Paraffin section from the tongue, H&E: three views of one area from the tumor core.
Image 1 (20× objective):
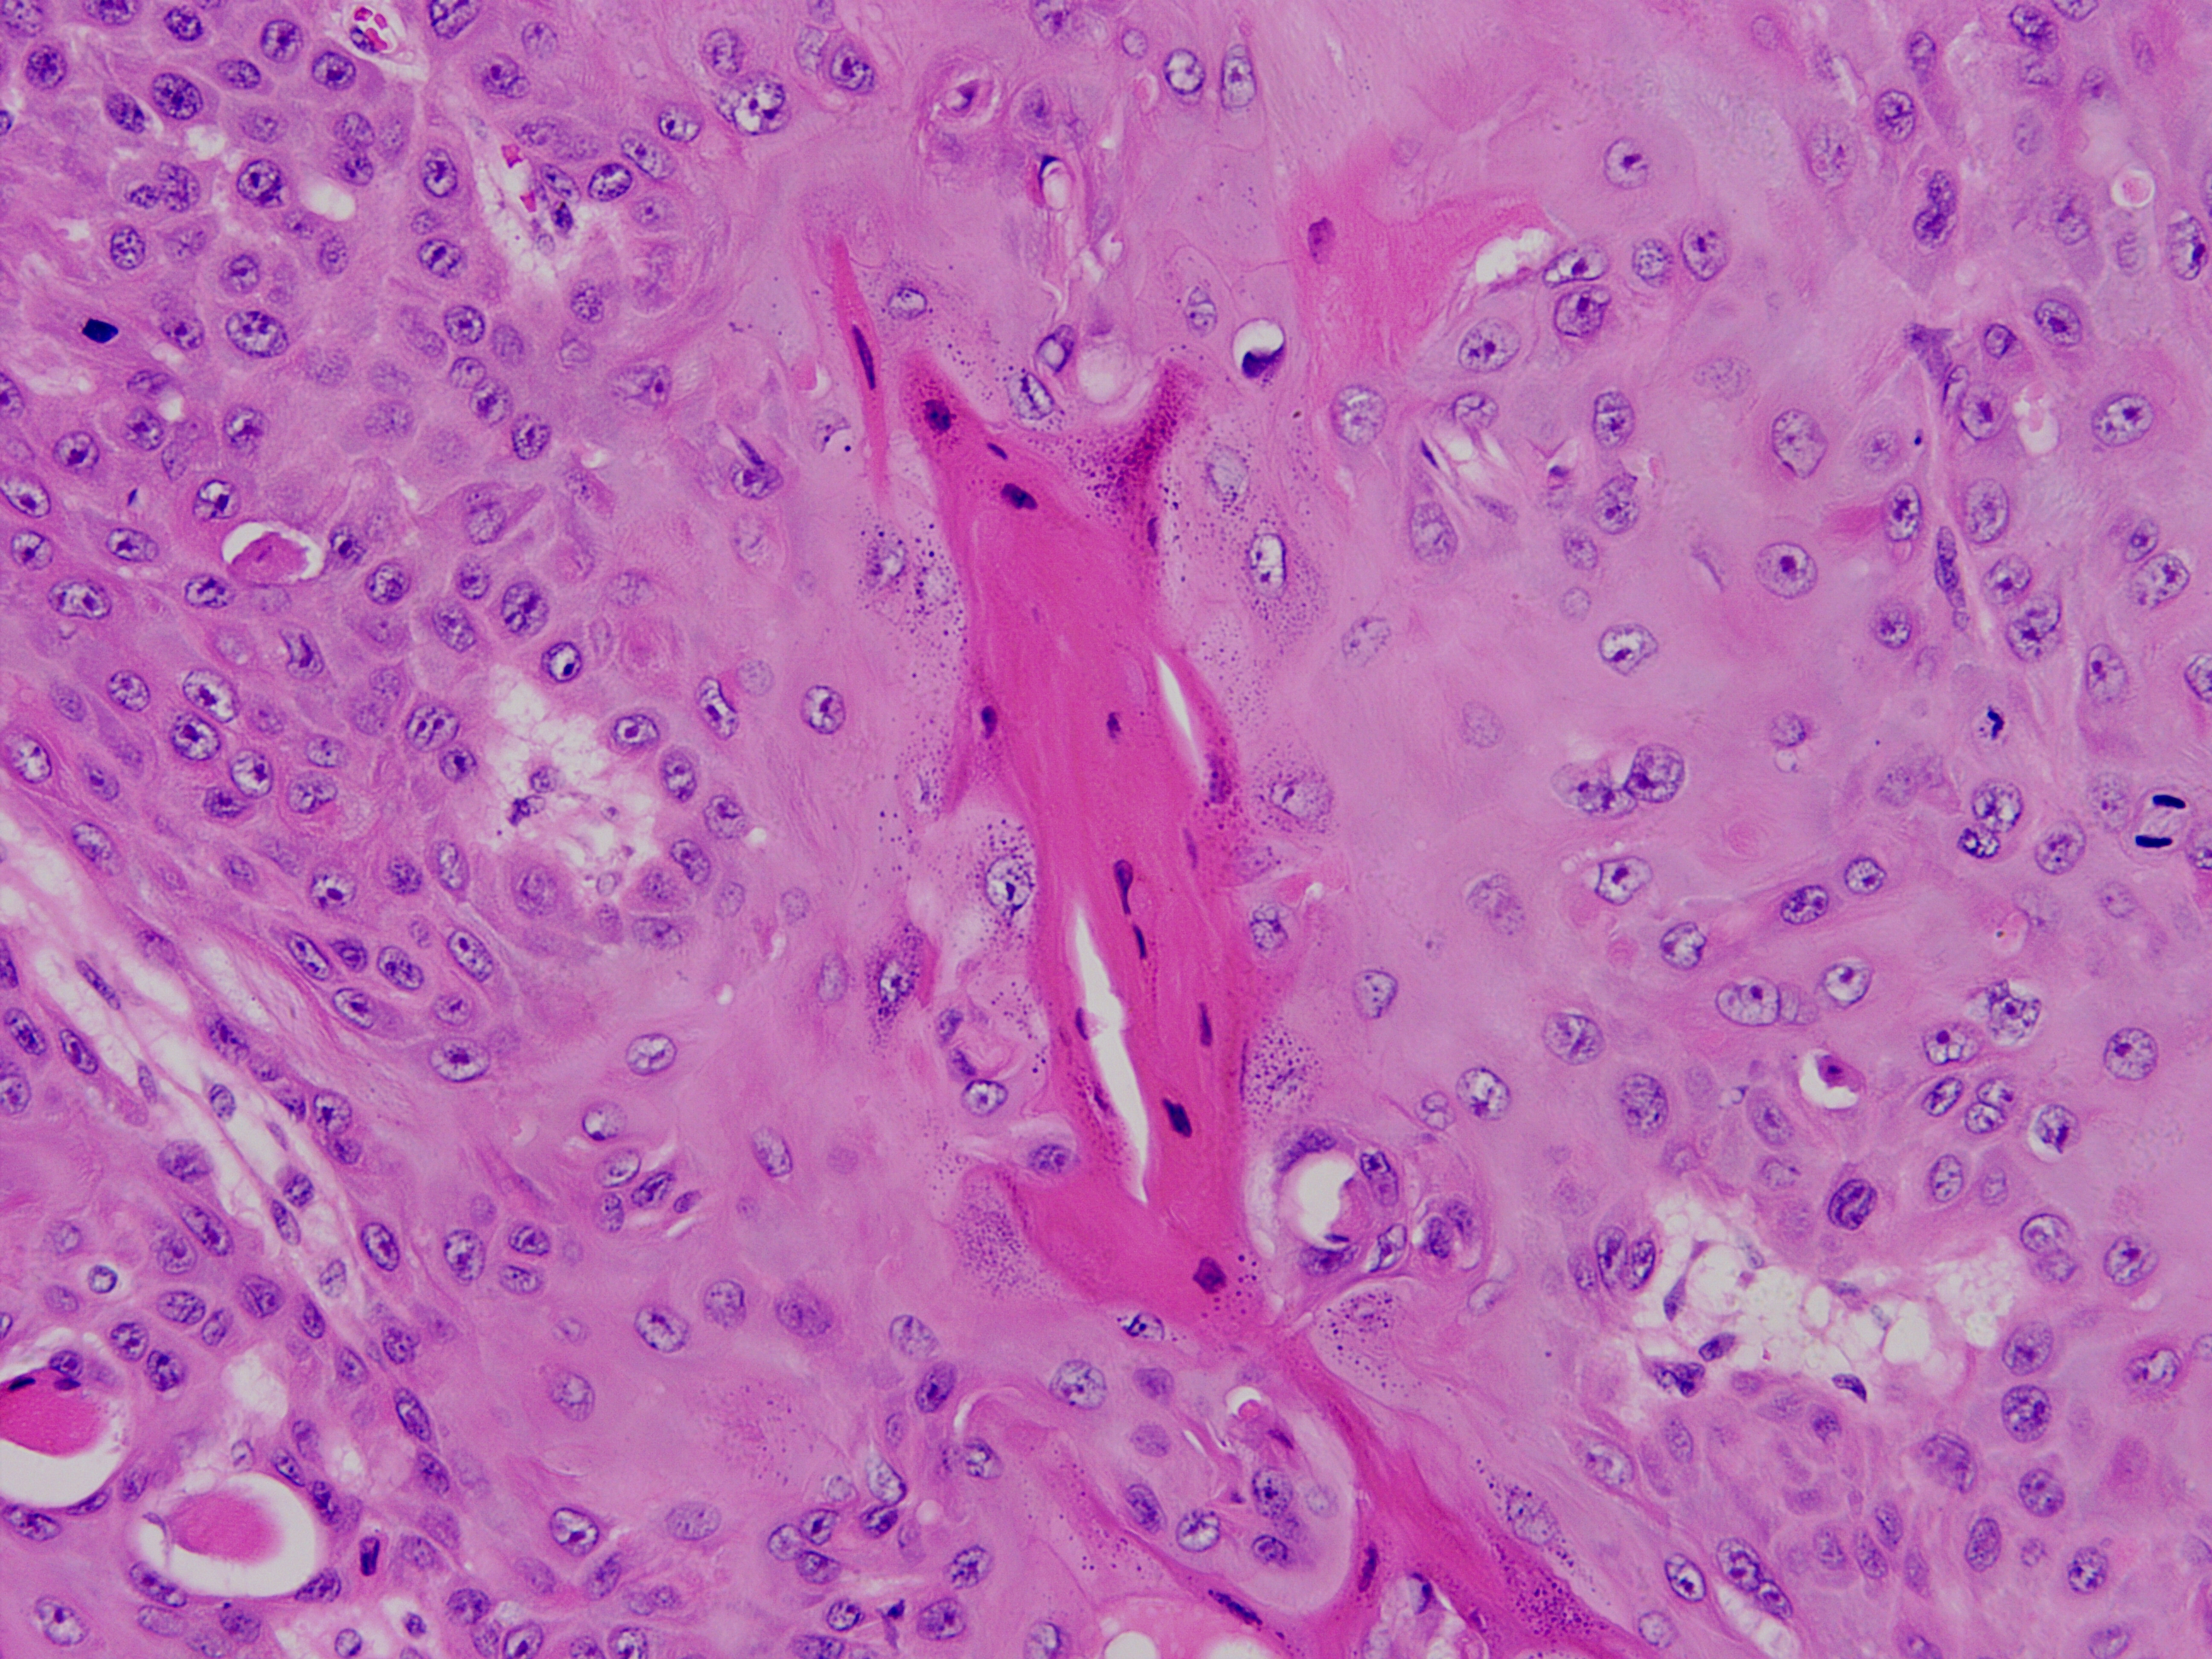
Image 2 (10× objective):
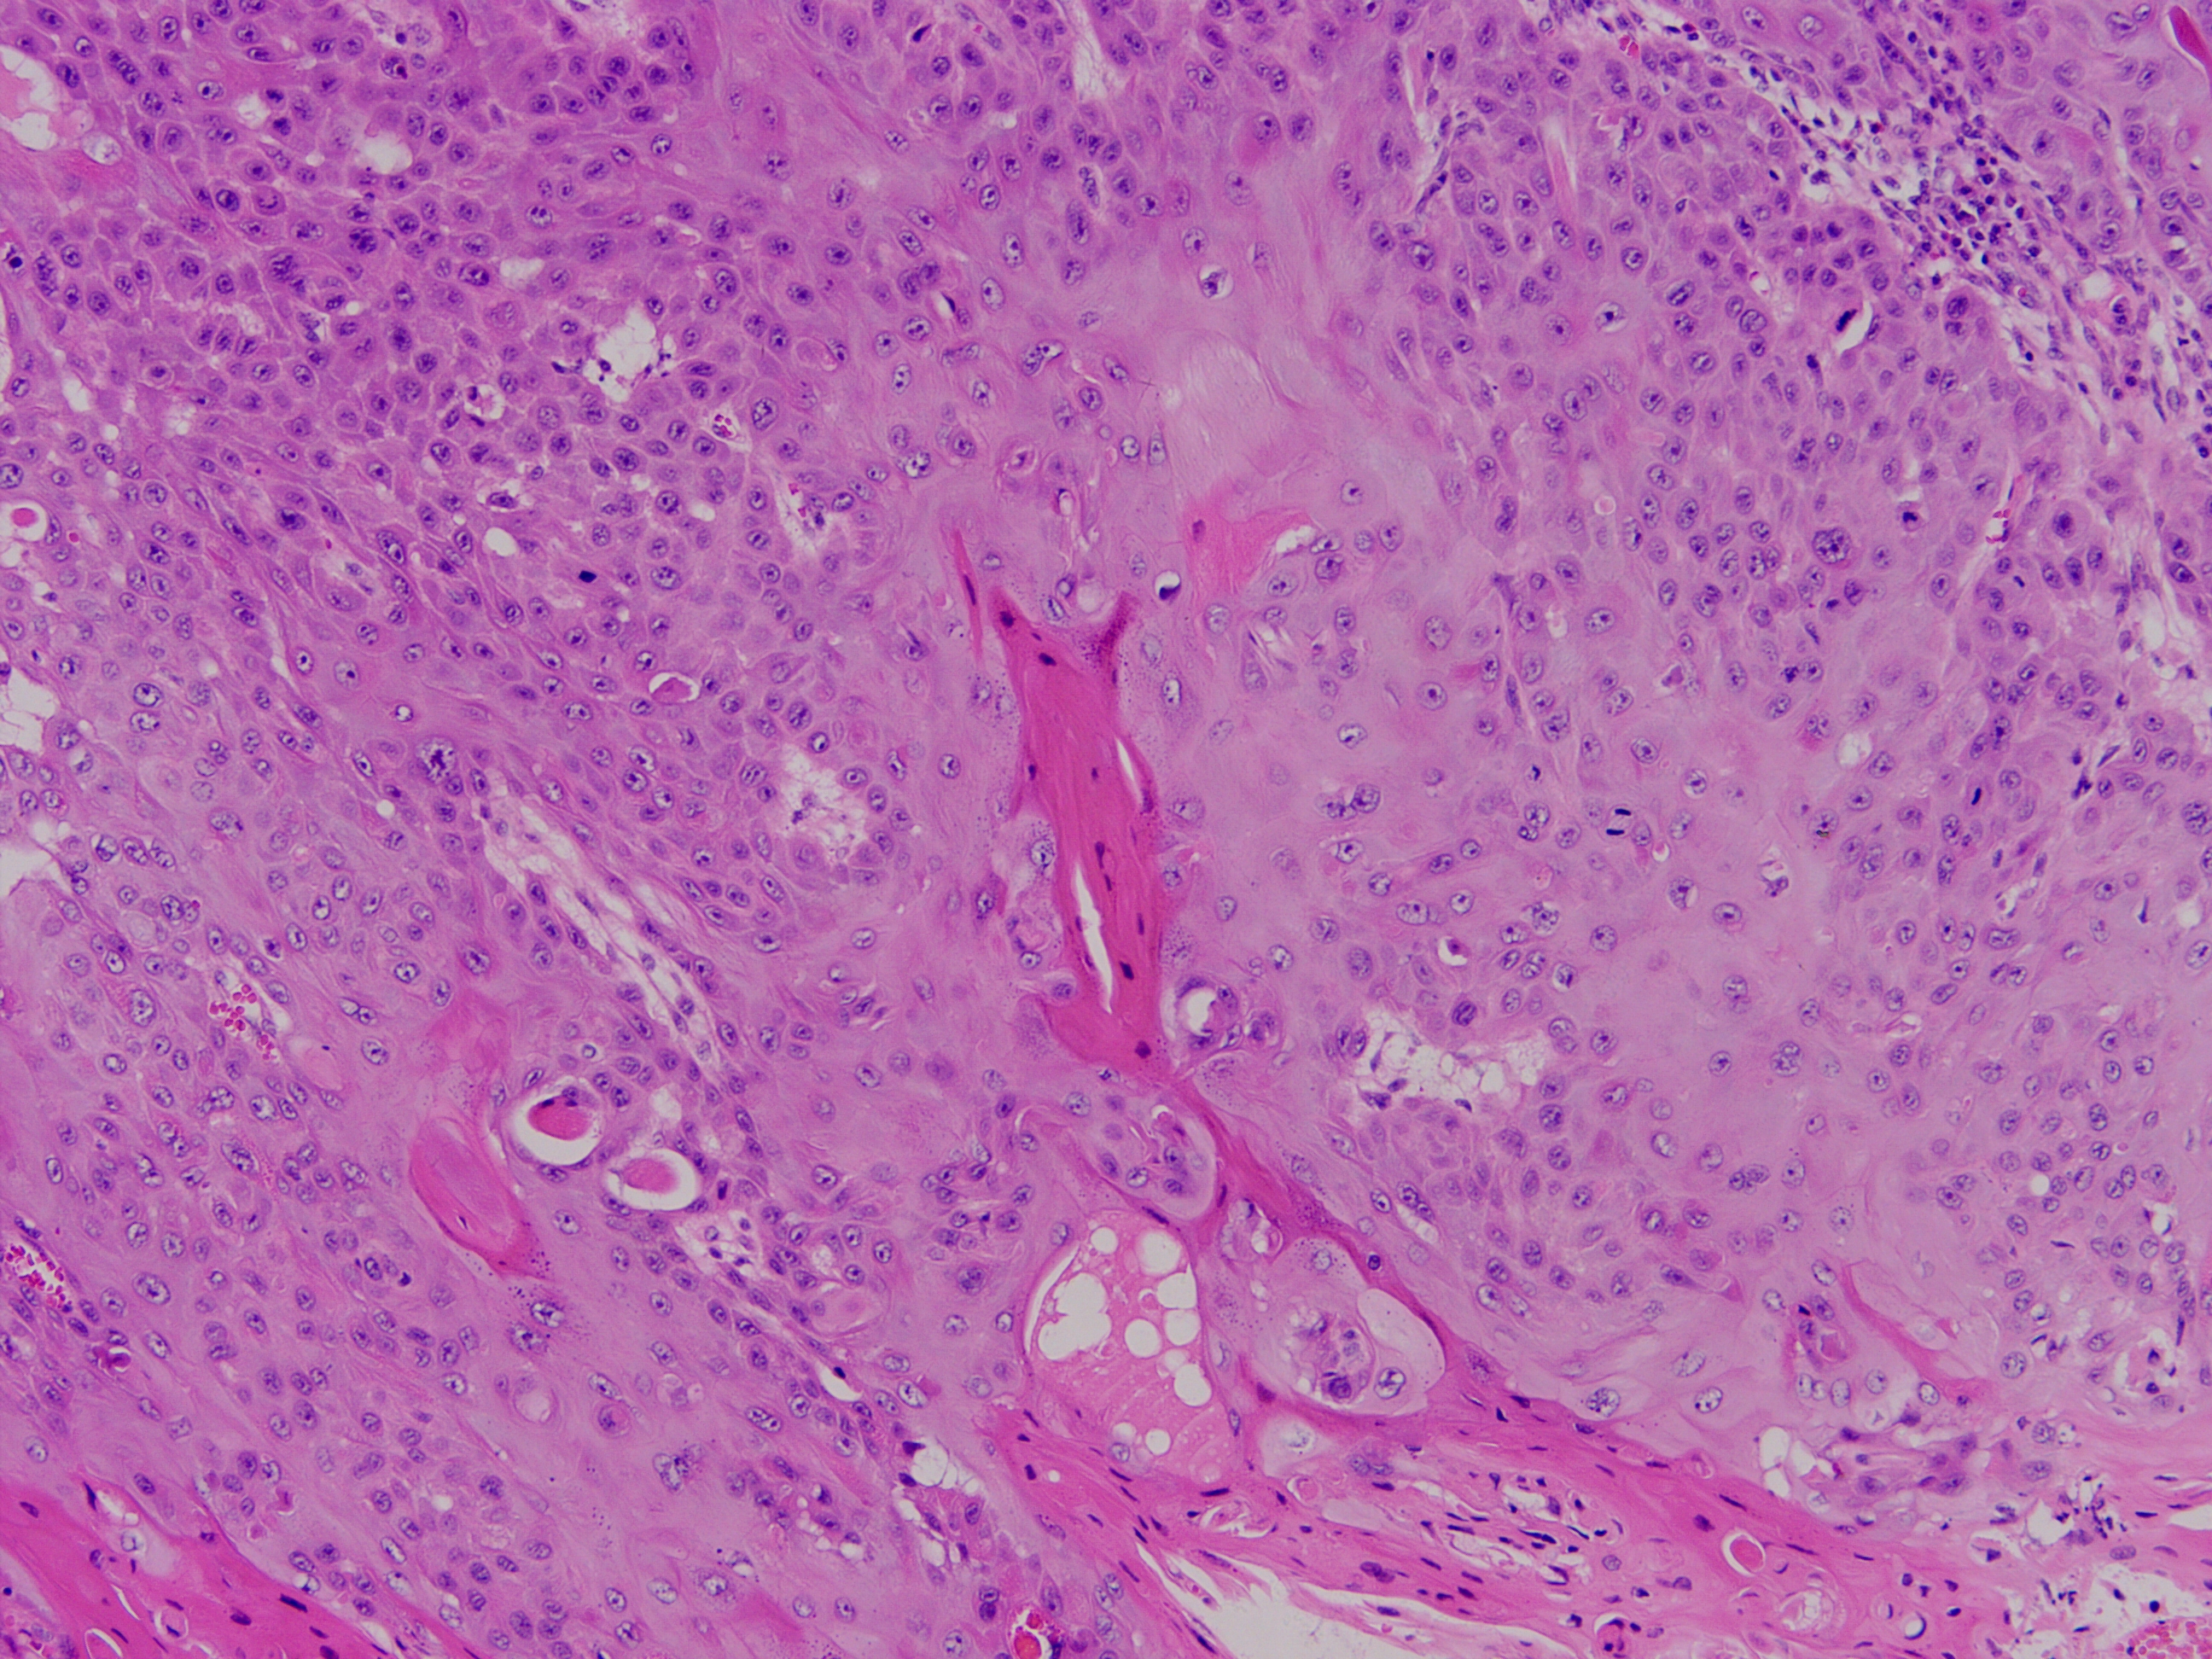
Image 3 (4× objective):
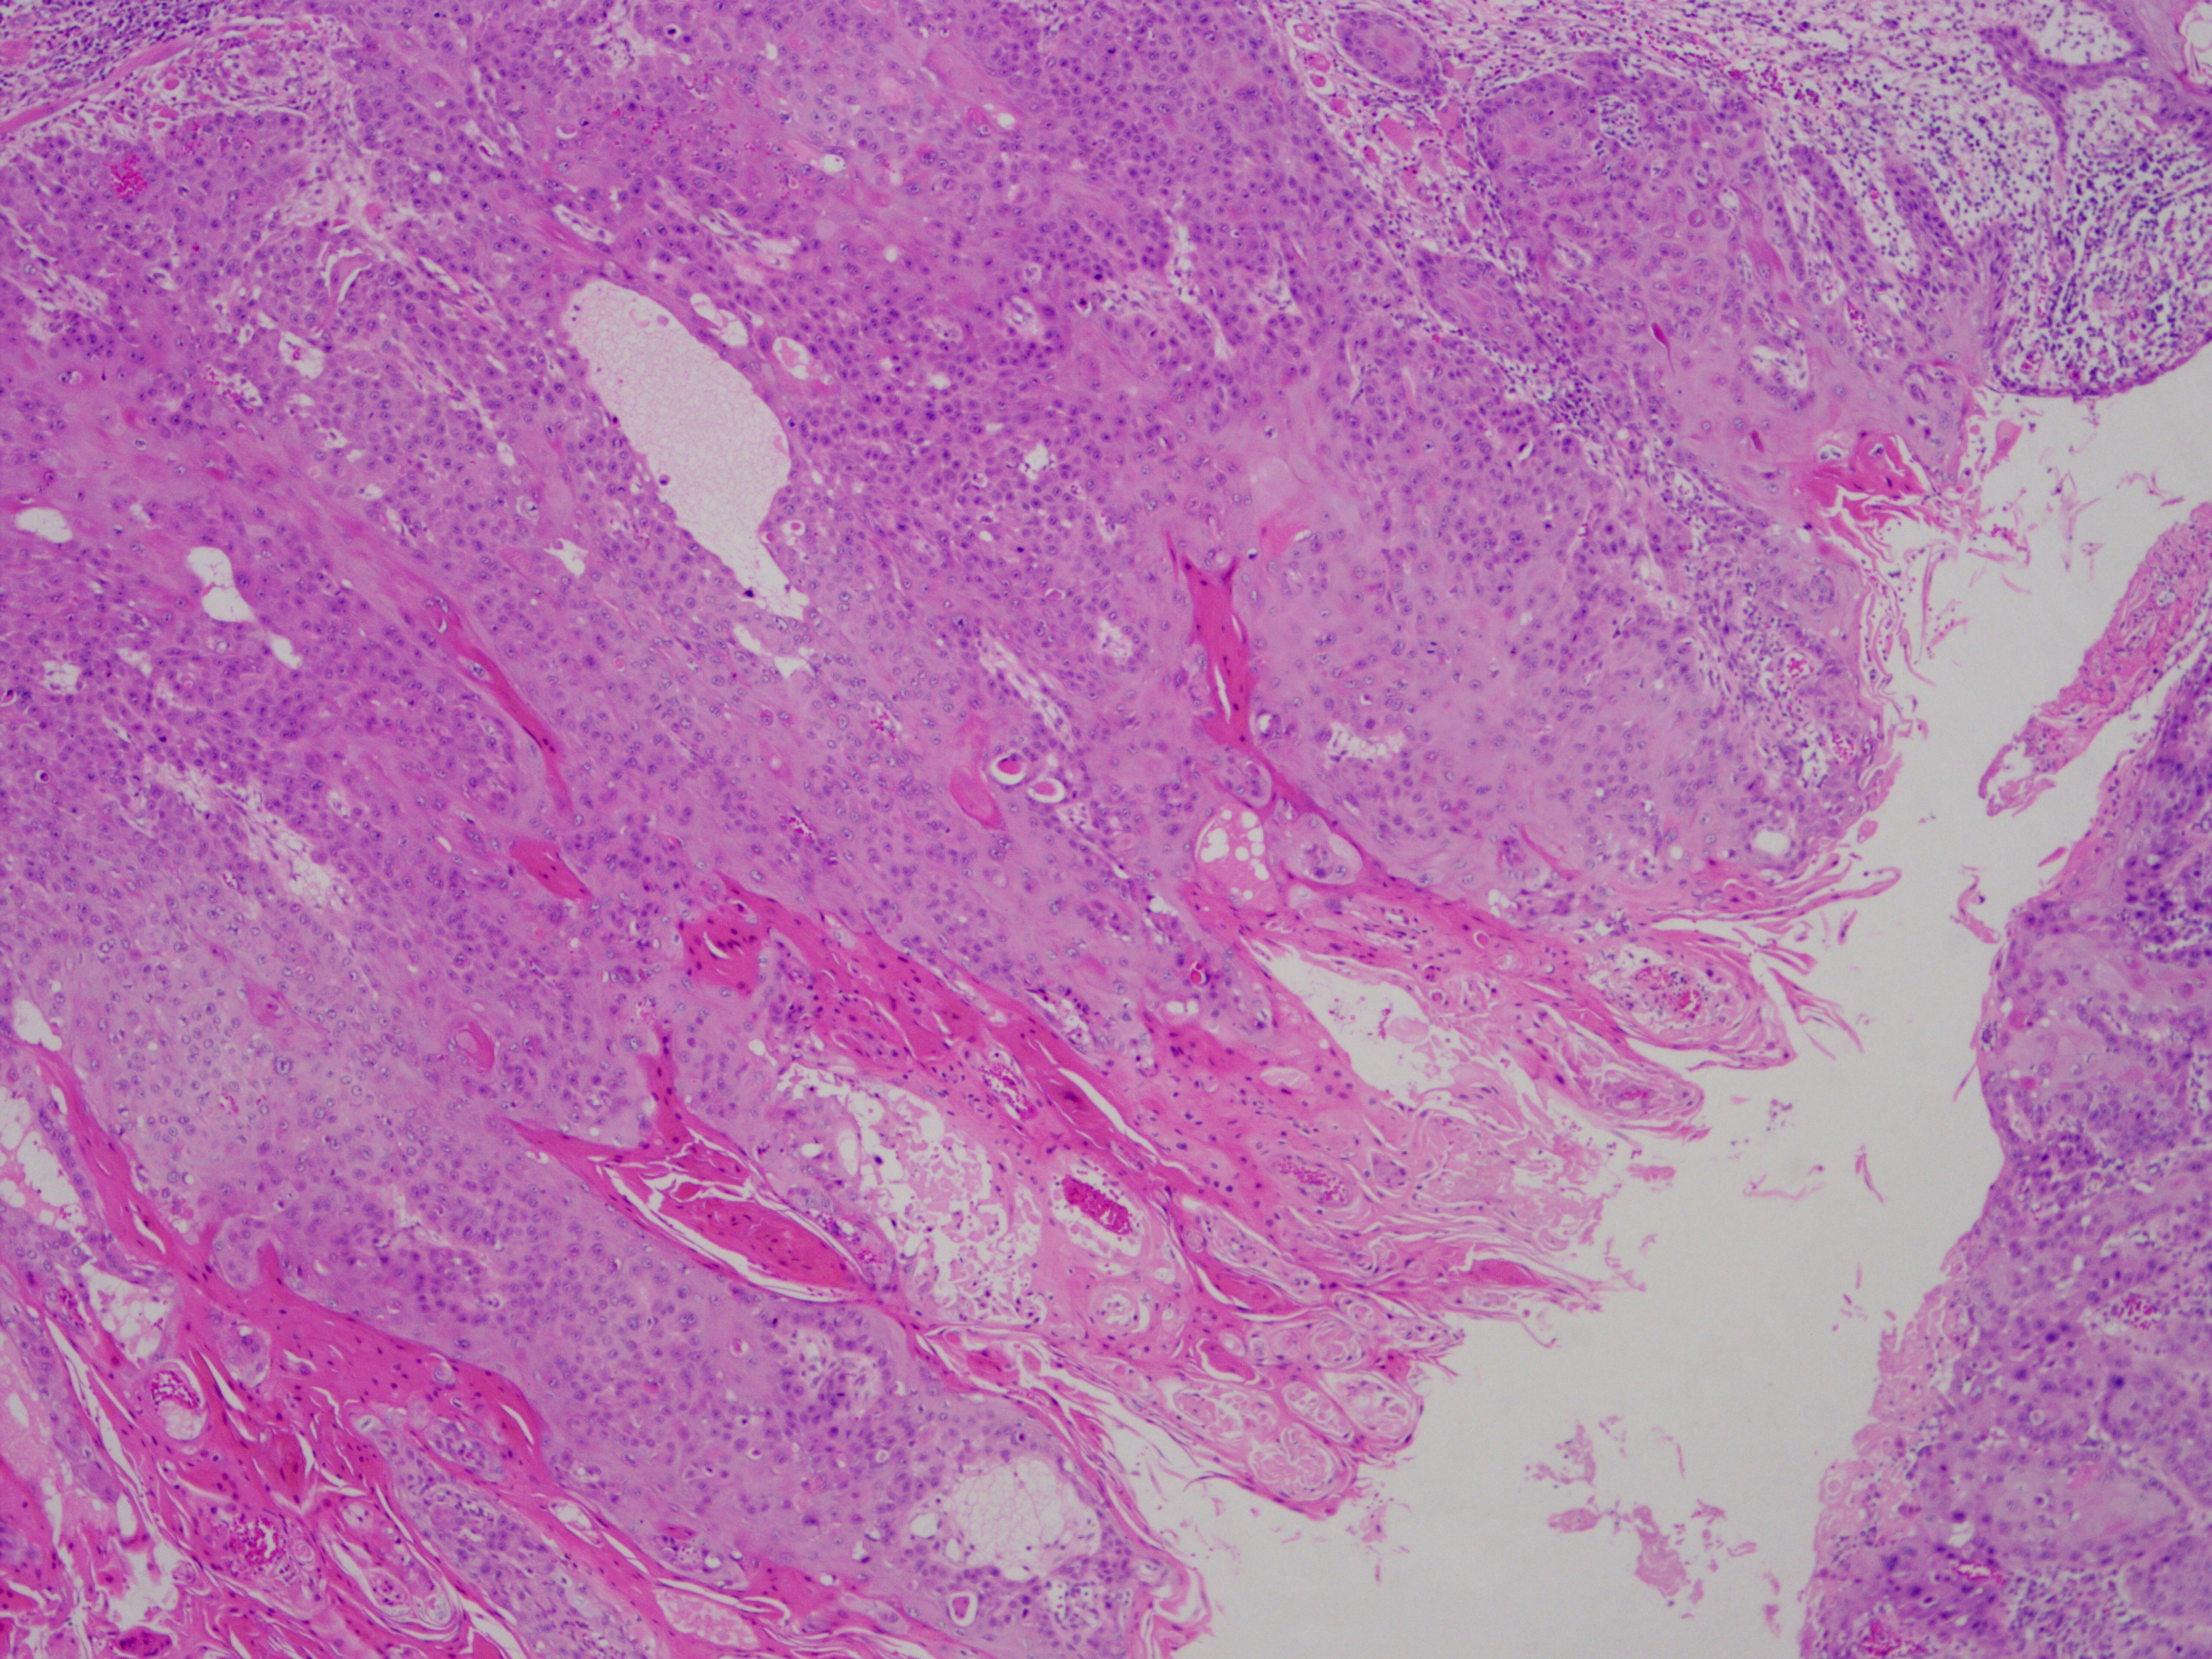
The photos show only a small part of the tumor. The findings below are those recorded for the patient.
Diagnosis: oral squamous cell carcinoma
Tumor differentiation: moderately differentiated
Perineural invasion: not noted
Intravascular tumor emboli: not noted
Lymph node metastasis: not noted
Surgical margin: clear of tumor